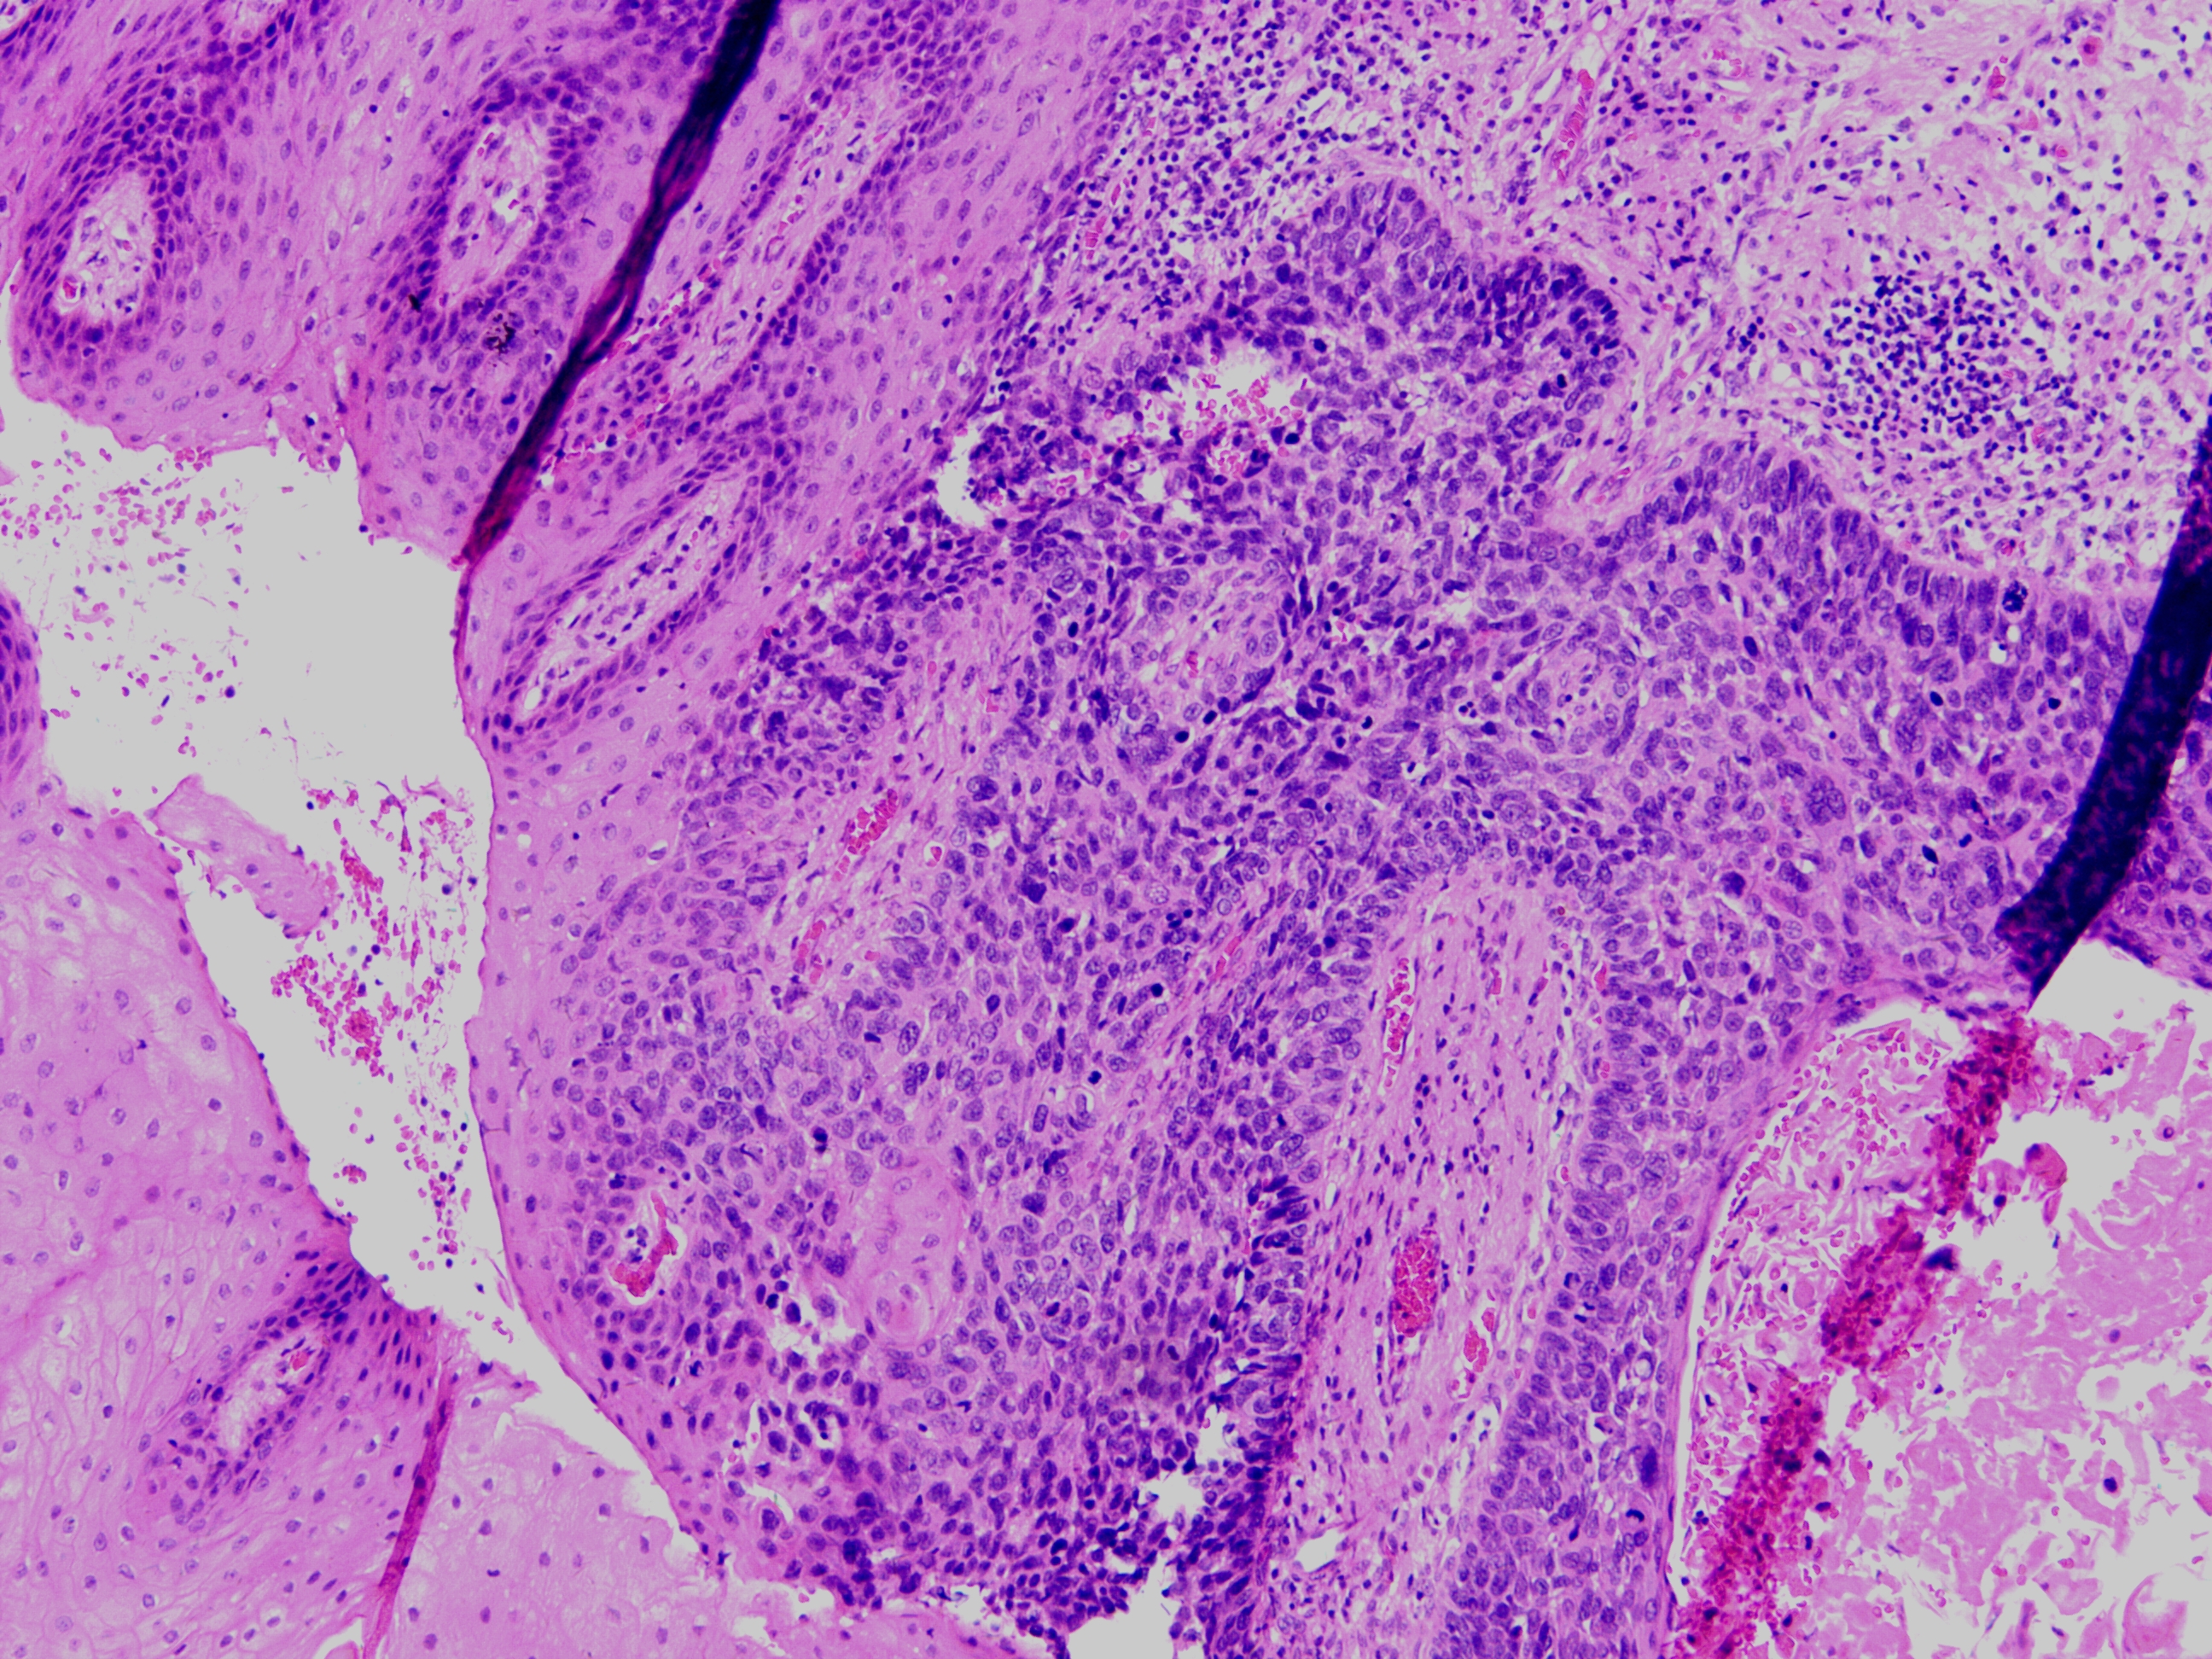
Image 1: H&E stain, ×100.
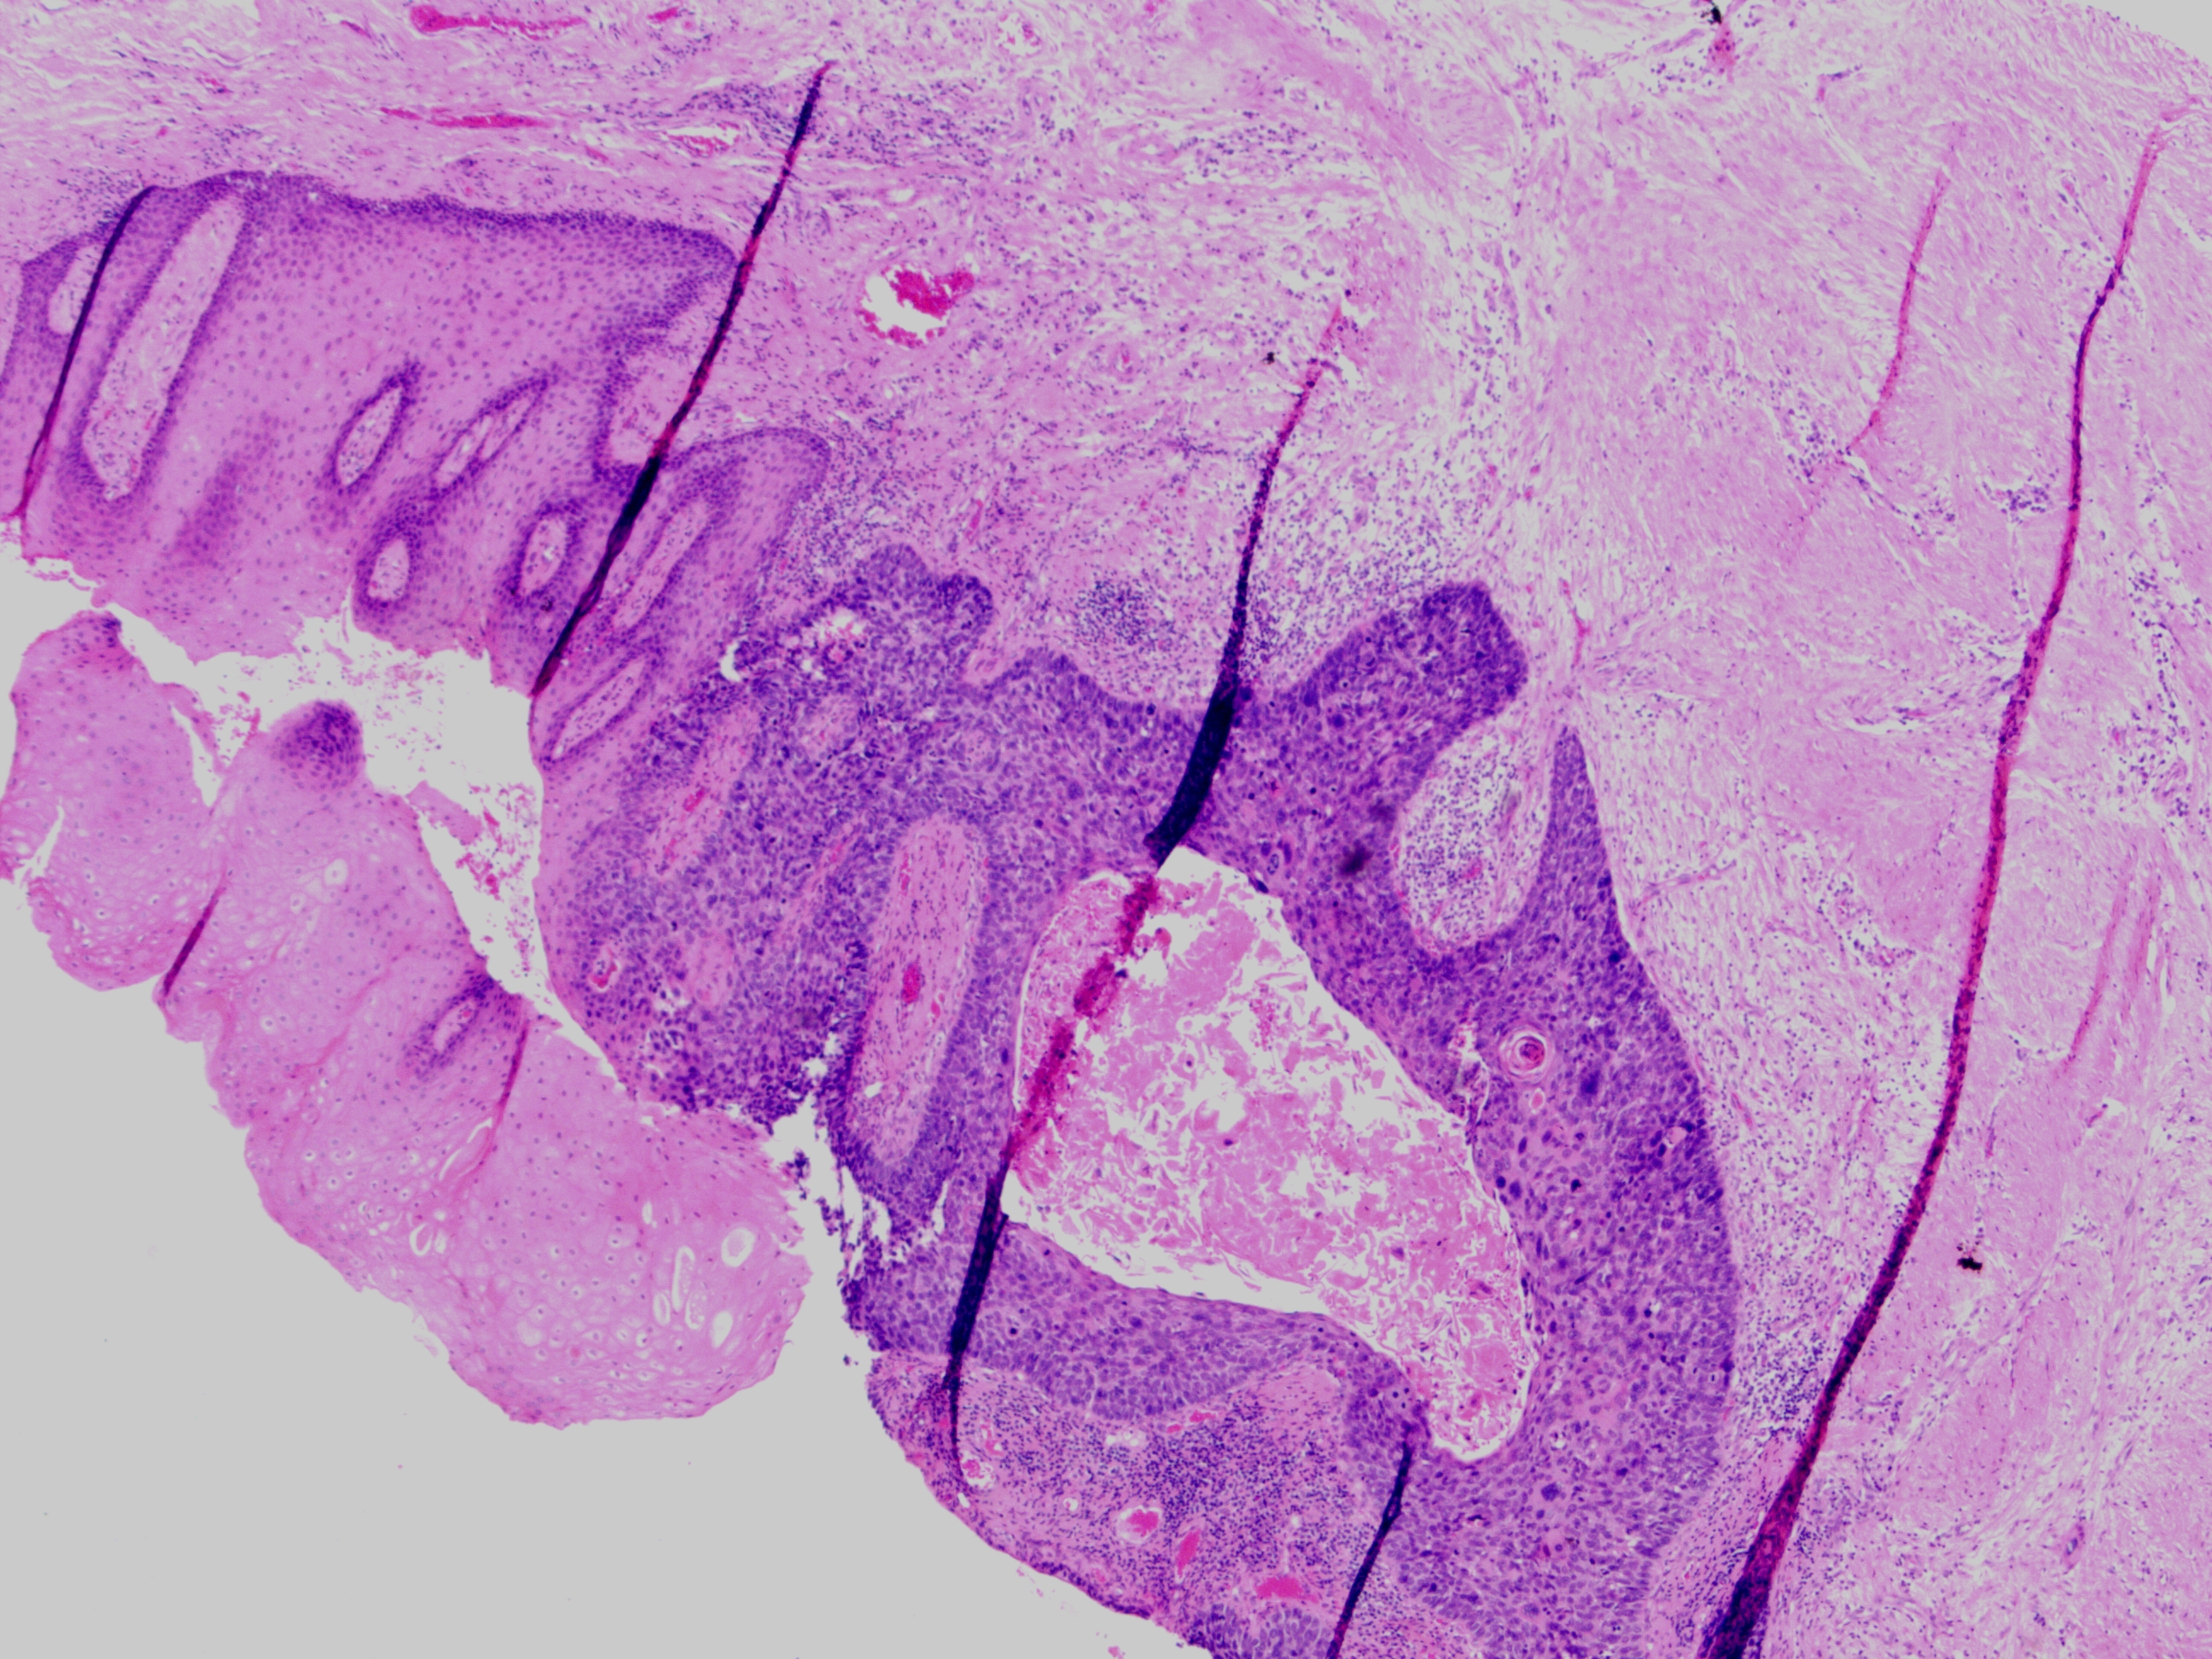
Image 2: H&E stain, ×40.
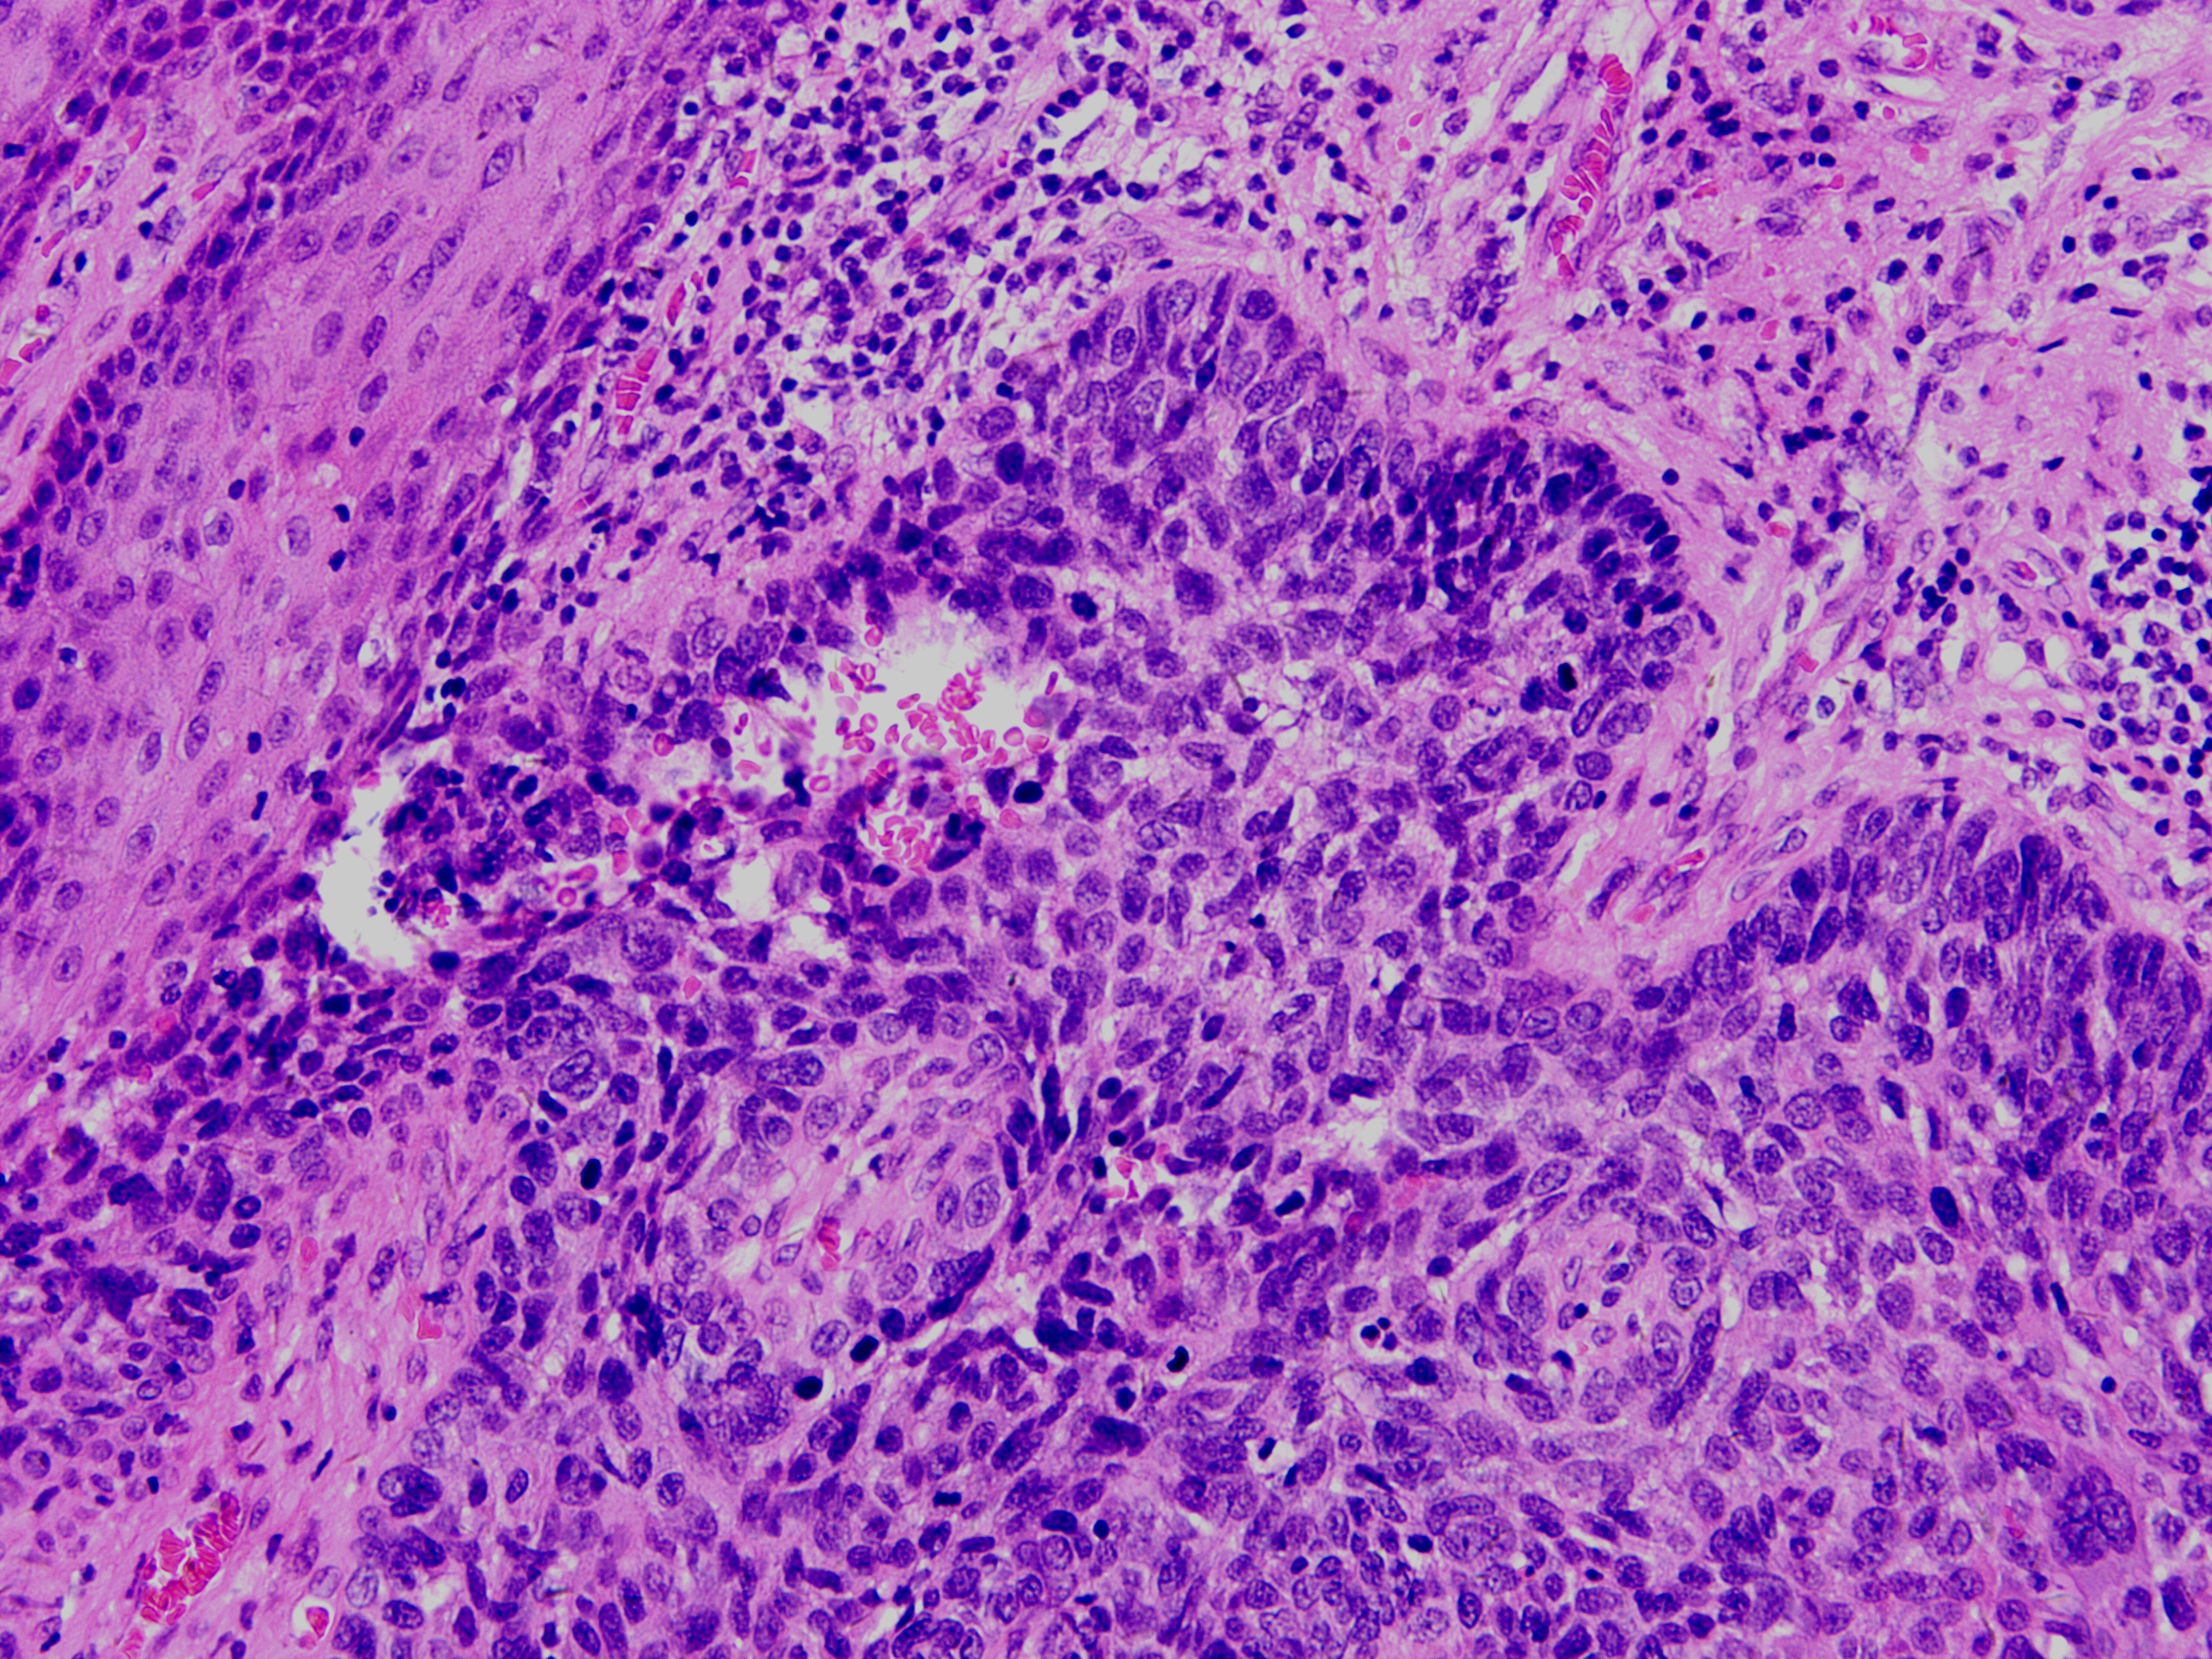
Image 3: H&E stain, ×200.
Histology of a lesion of the tongue (H&E). The pathologist photographed the lesion.
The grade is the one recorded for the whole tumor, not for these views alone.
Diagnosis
Moderately differentiated squamous cell carcinoma of the tongue.